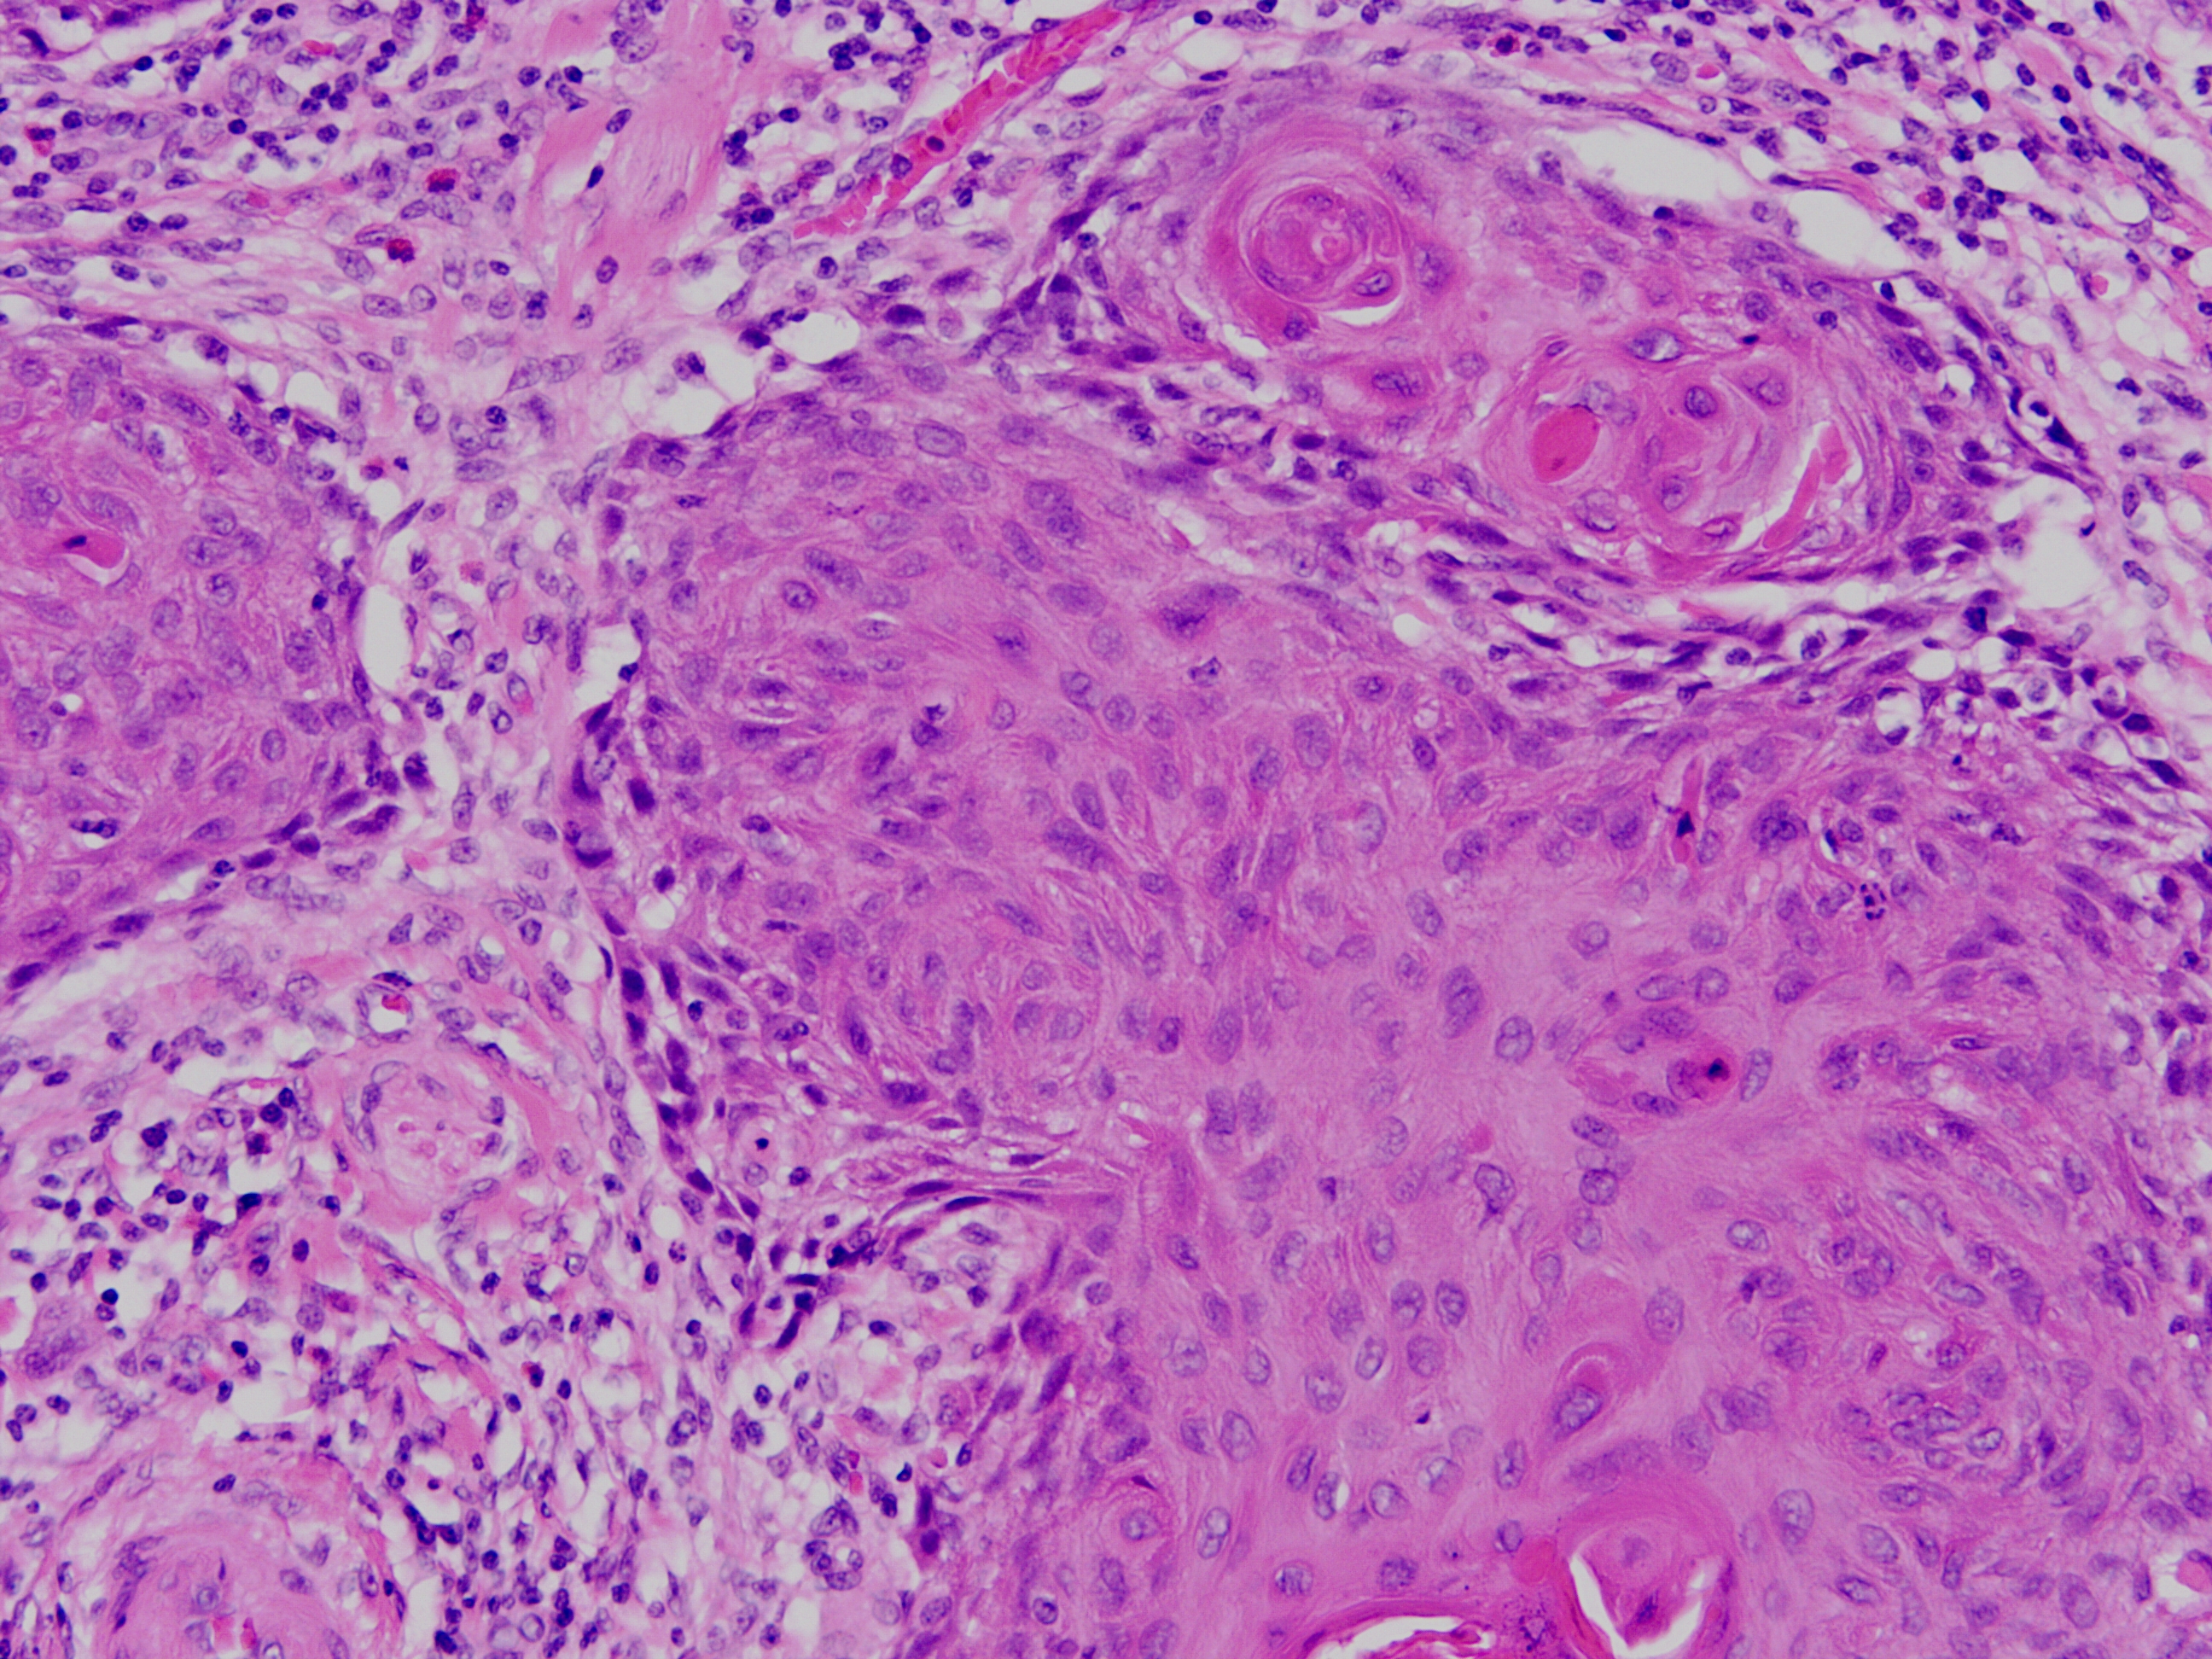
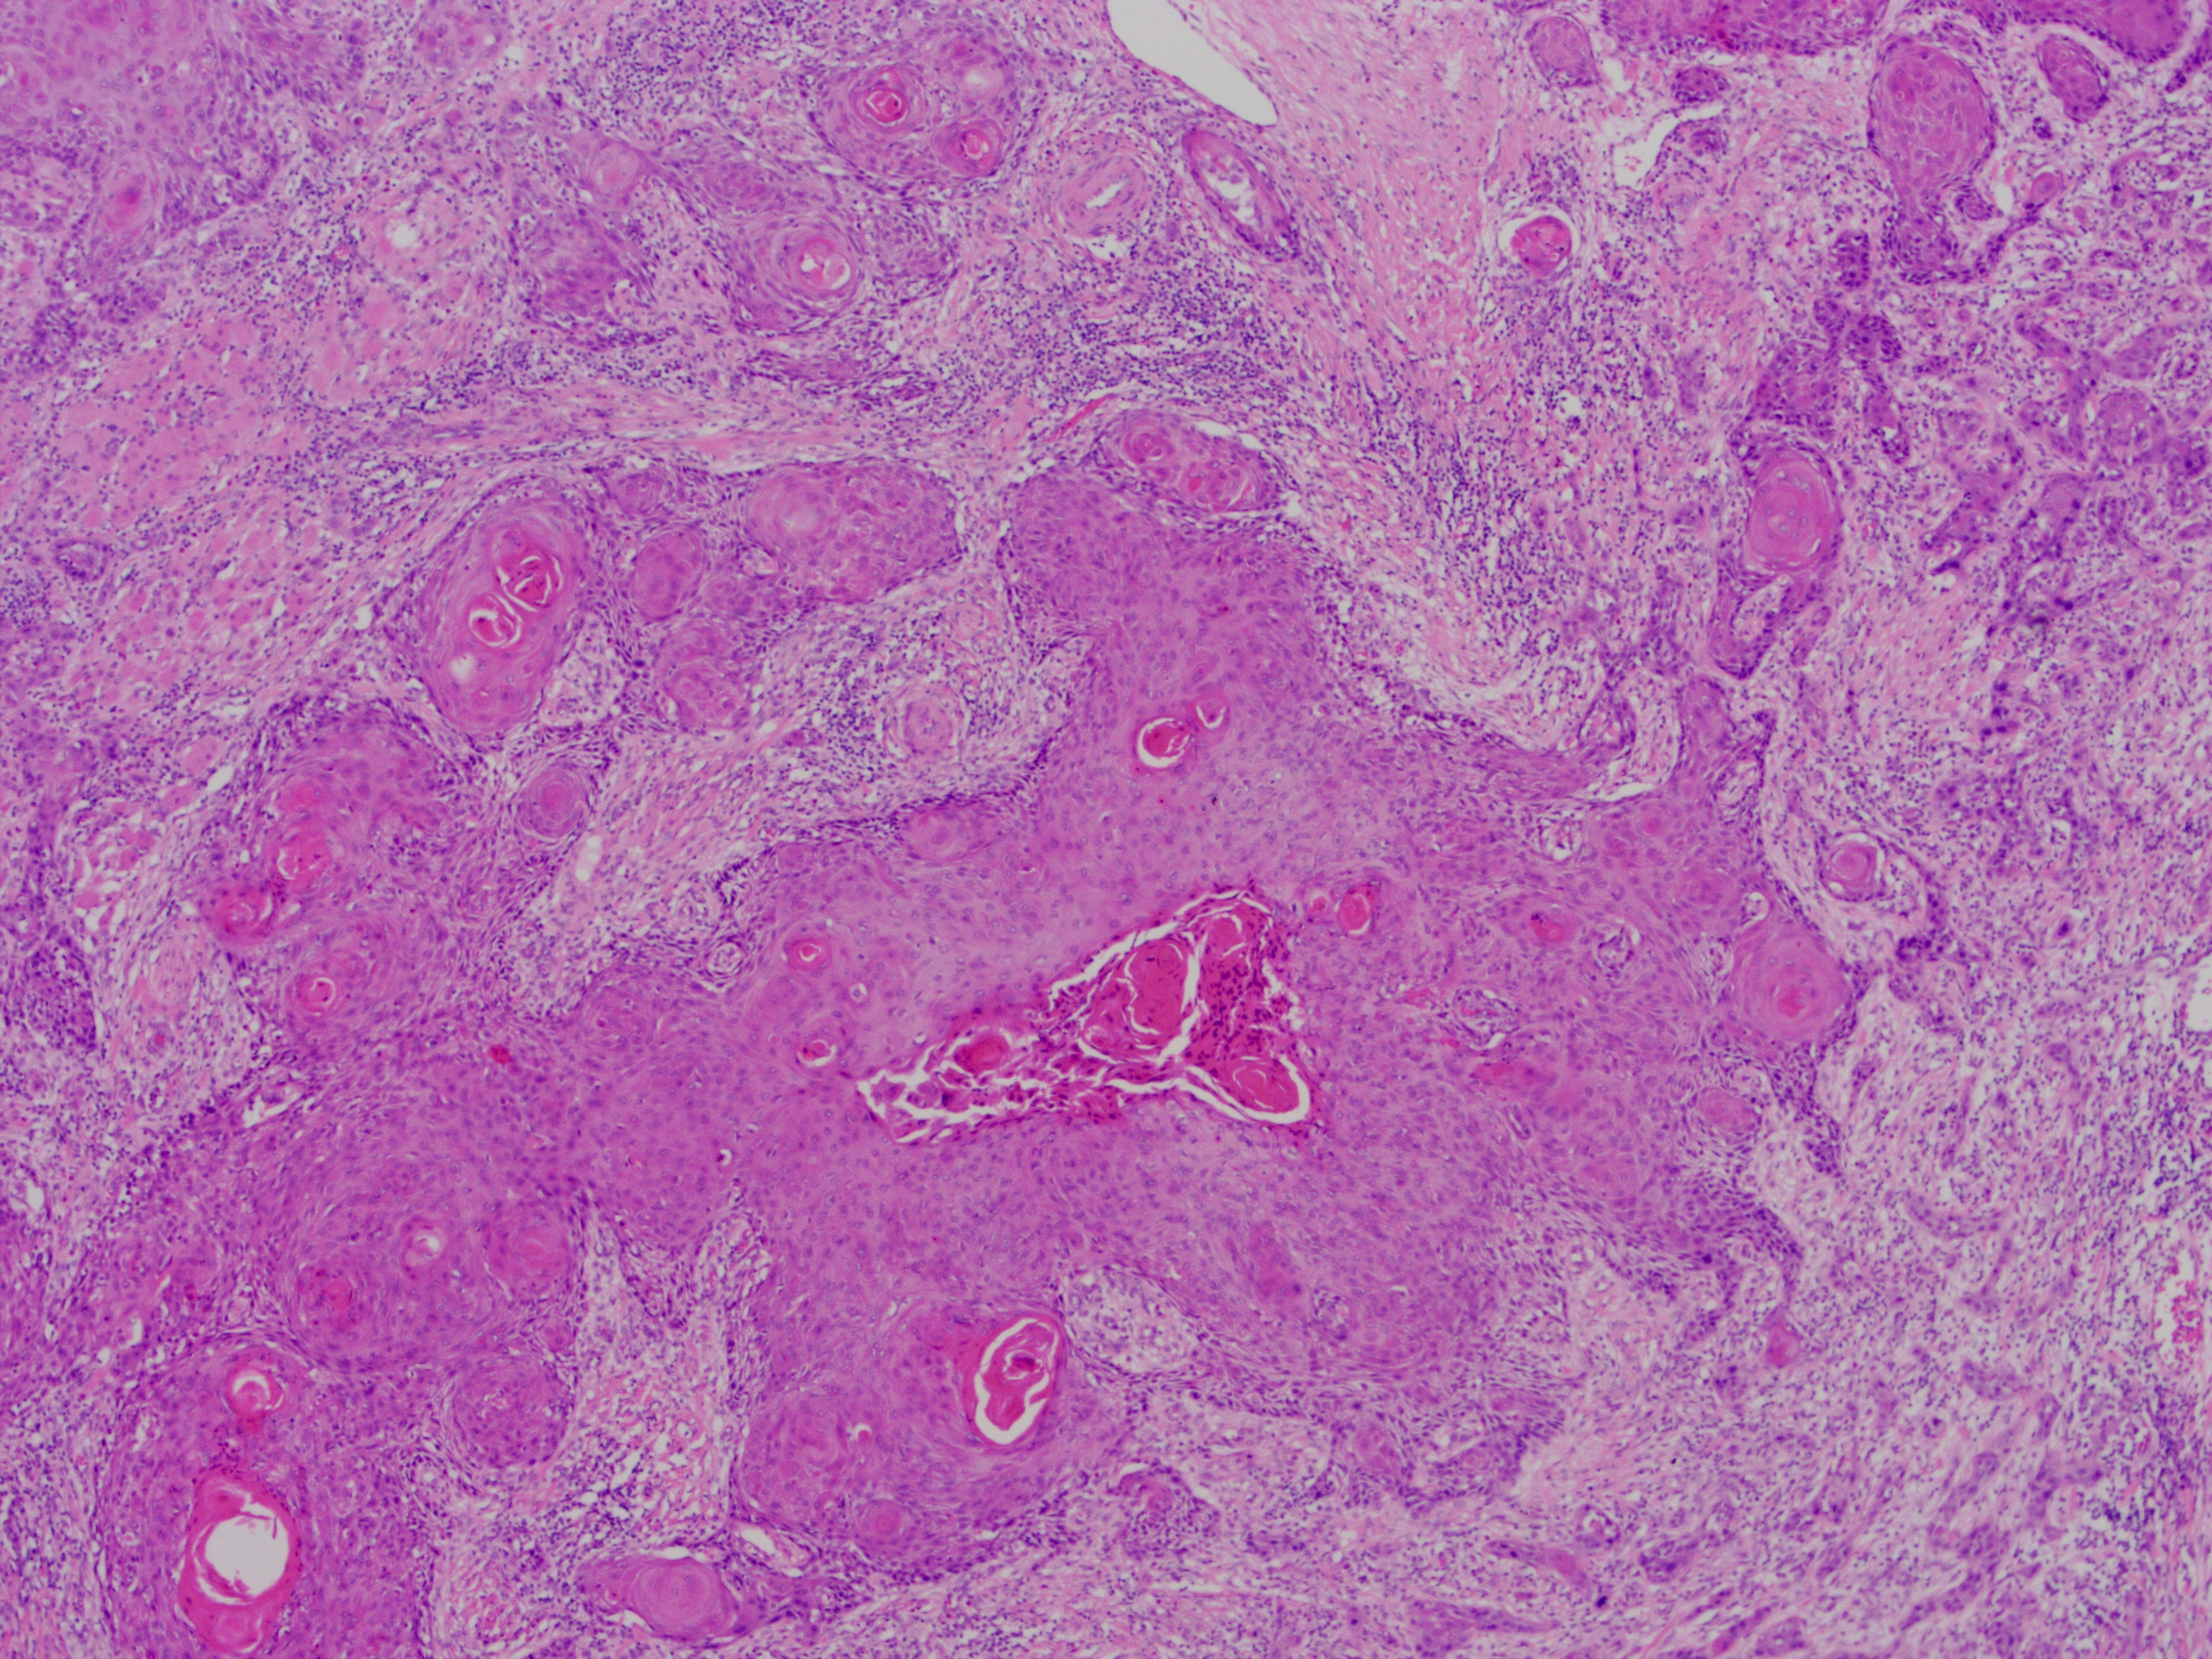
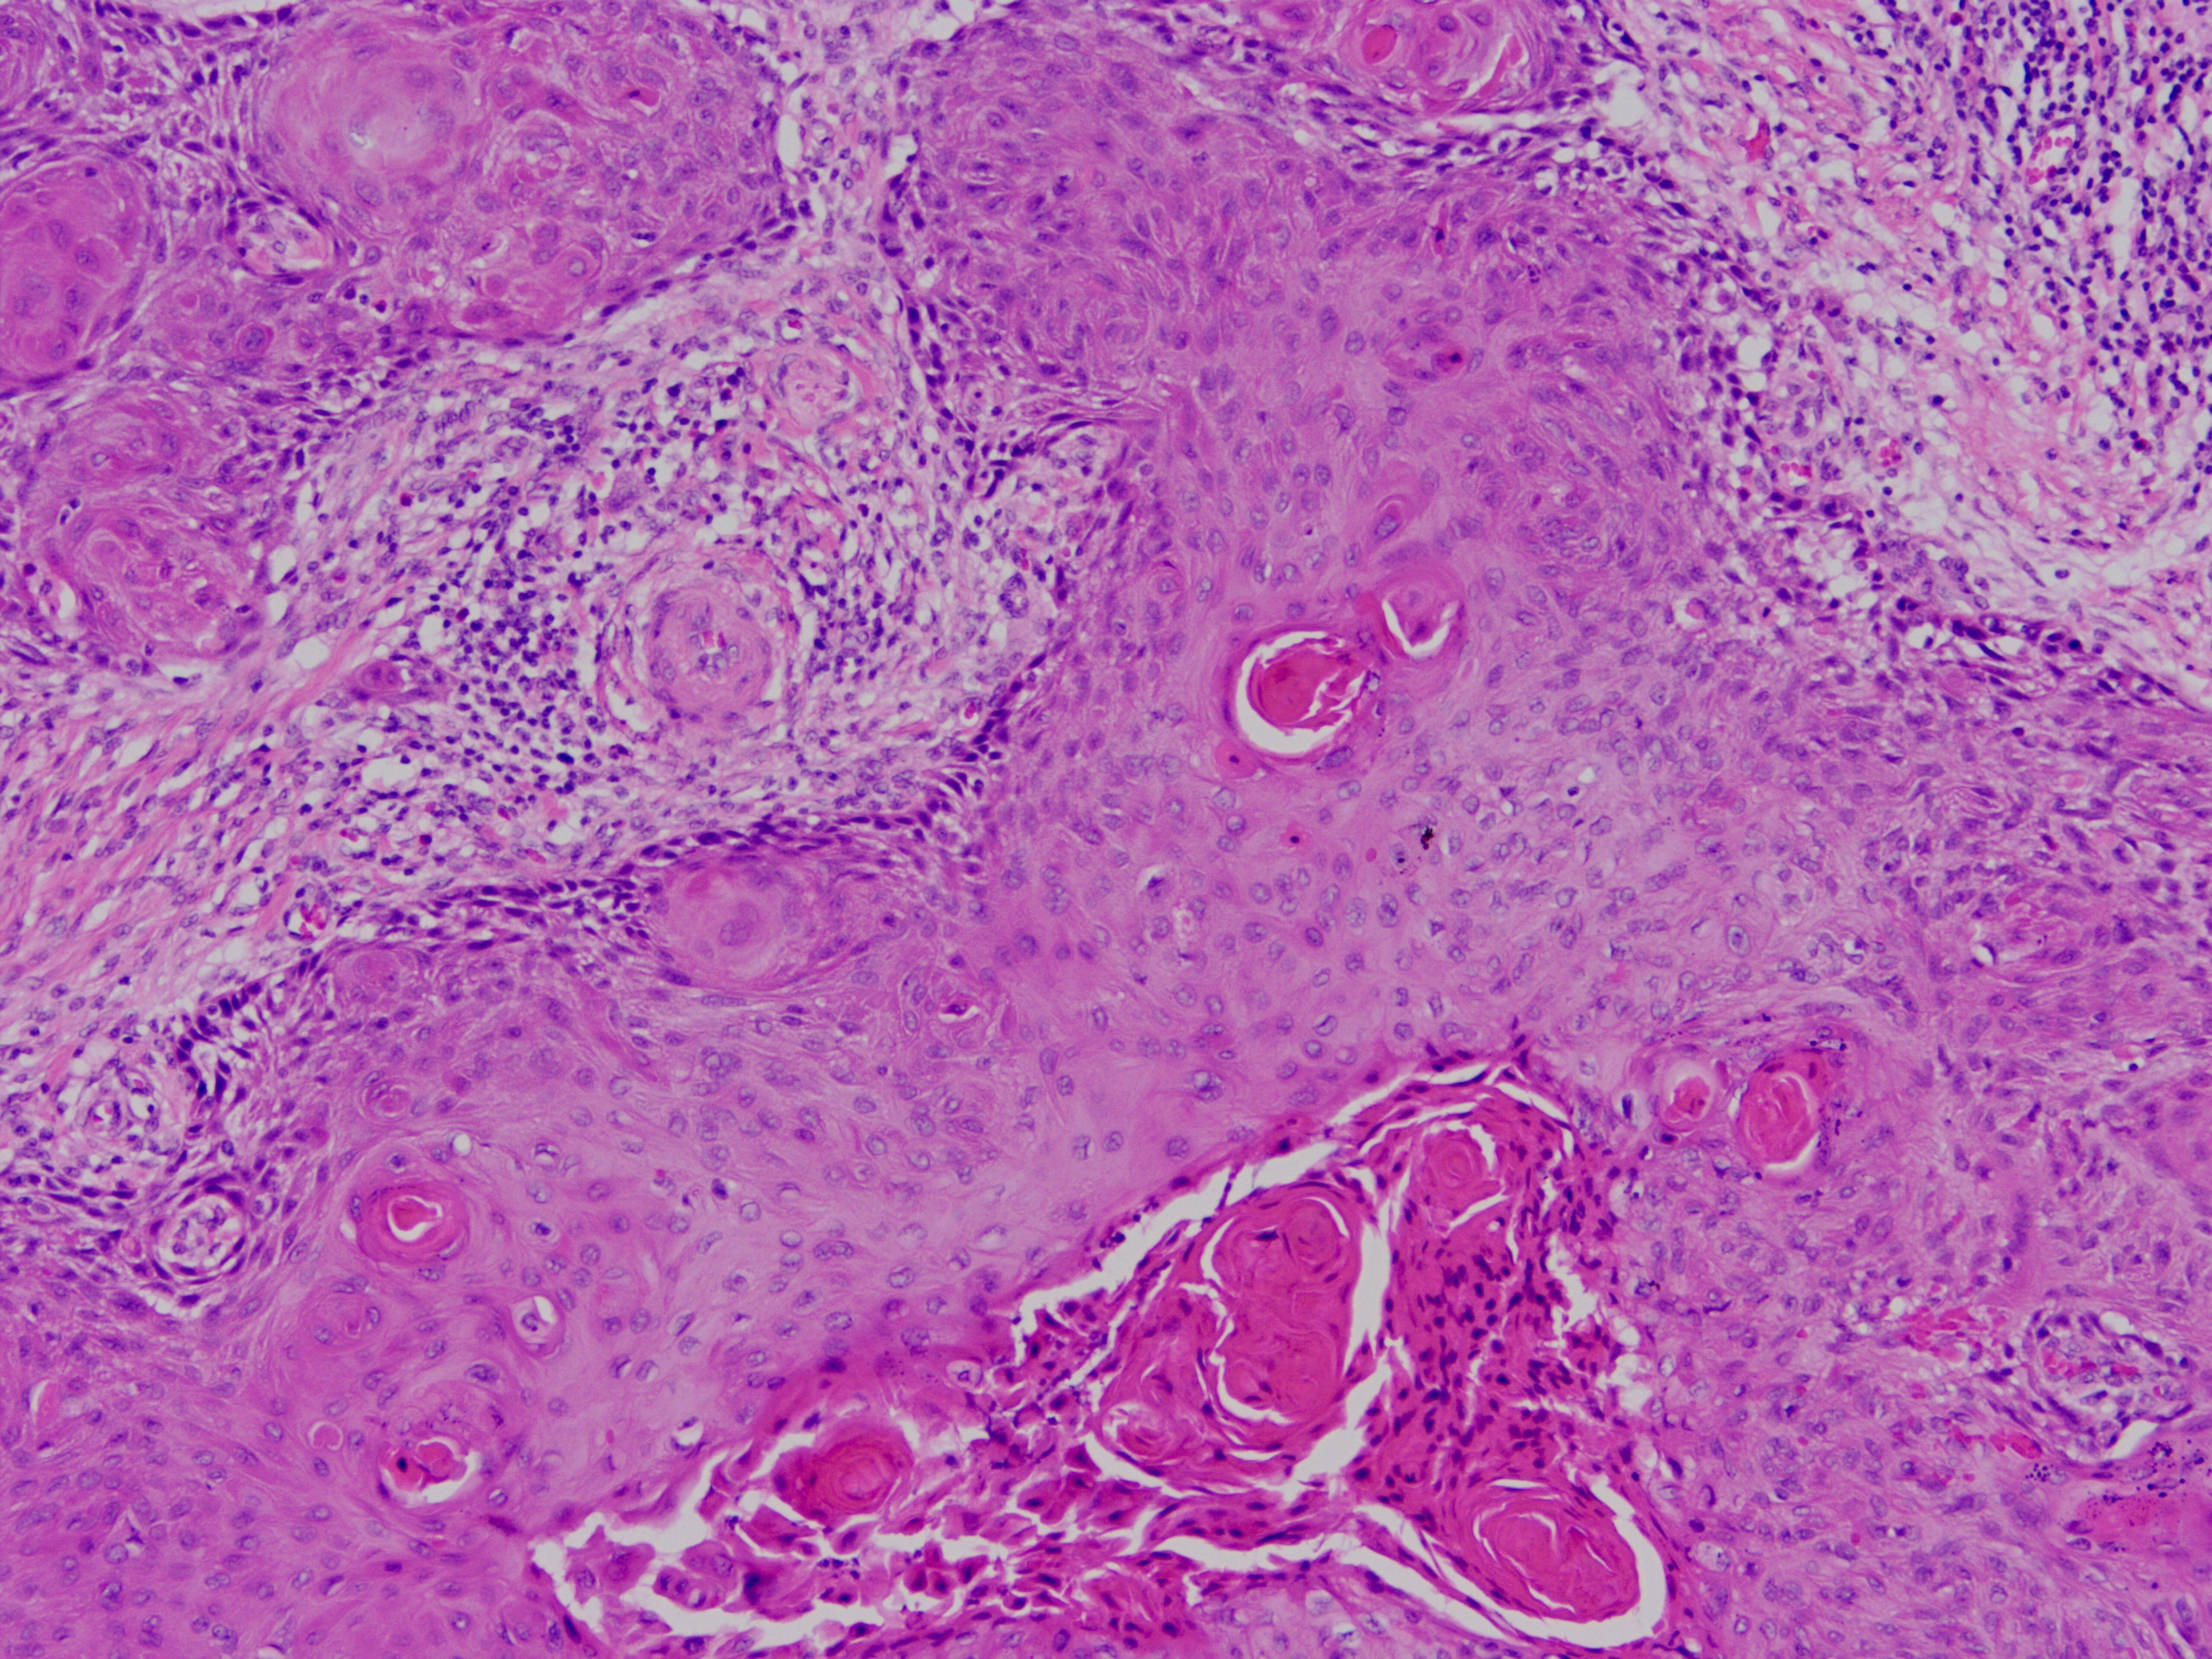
Hematoxylin and eosin section from the tongue, with the tumor core photographed through the microscope at ×200, ×40 and ×100, in that order.
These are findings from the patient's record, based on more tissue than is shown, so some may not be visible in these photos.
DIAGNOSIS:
Moderately differentiated squamous cell carcinoma (G2).
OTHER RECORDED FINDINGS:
Recorded findings include perineural invasion (PNI) and metastasis to head and neck lymph nodes. No evidence of vascular invasion is recorded. The record gives the resection margin as negative.